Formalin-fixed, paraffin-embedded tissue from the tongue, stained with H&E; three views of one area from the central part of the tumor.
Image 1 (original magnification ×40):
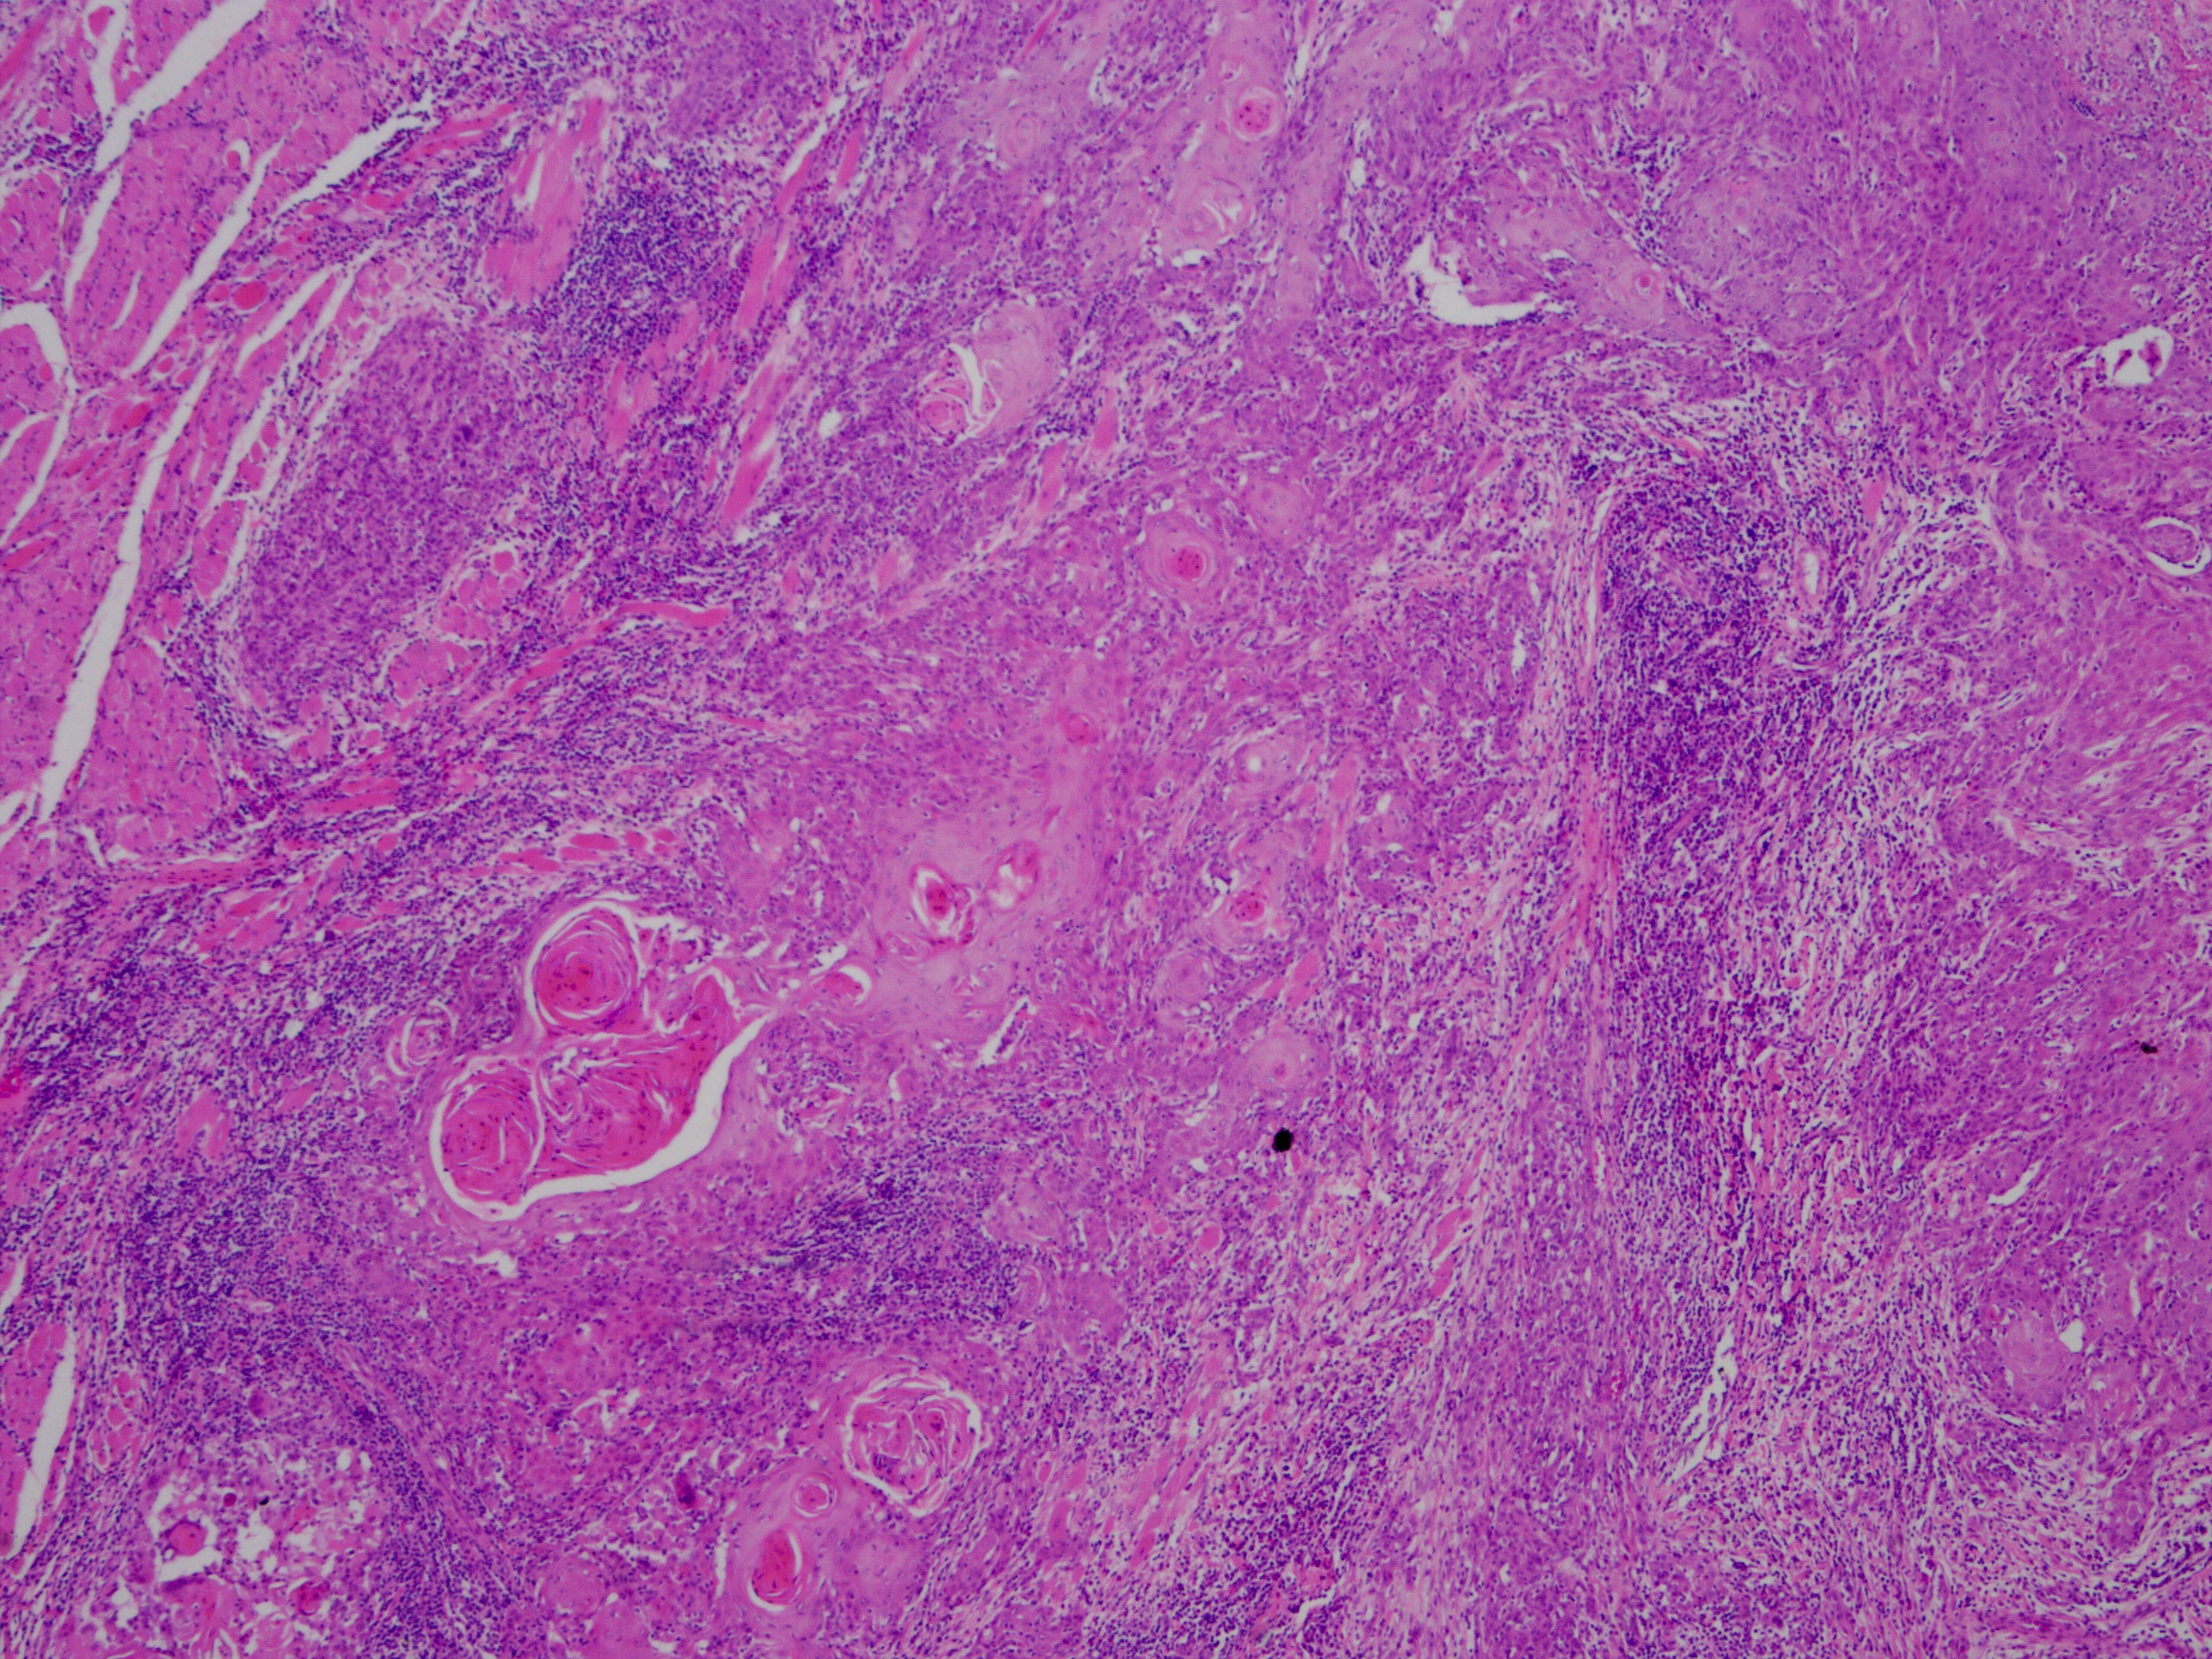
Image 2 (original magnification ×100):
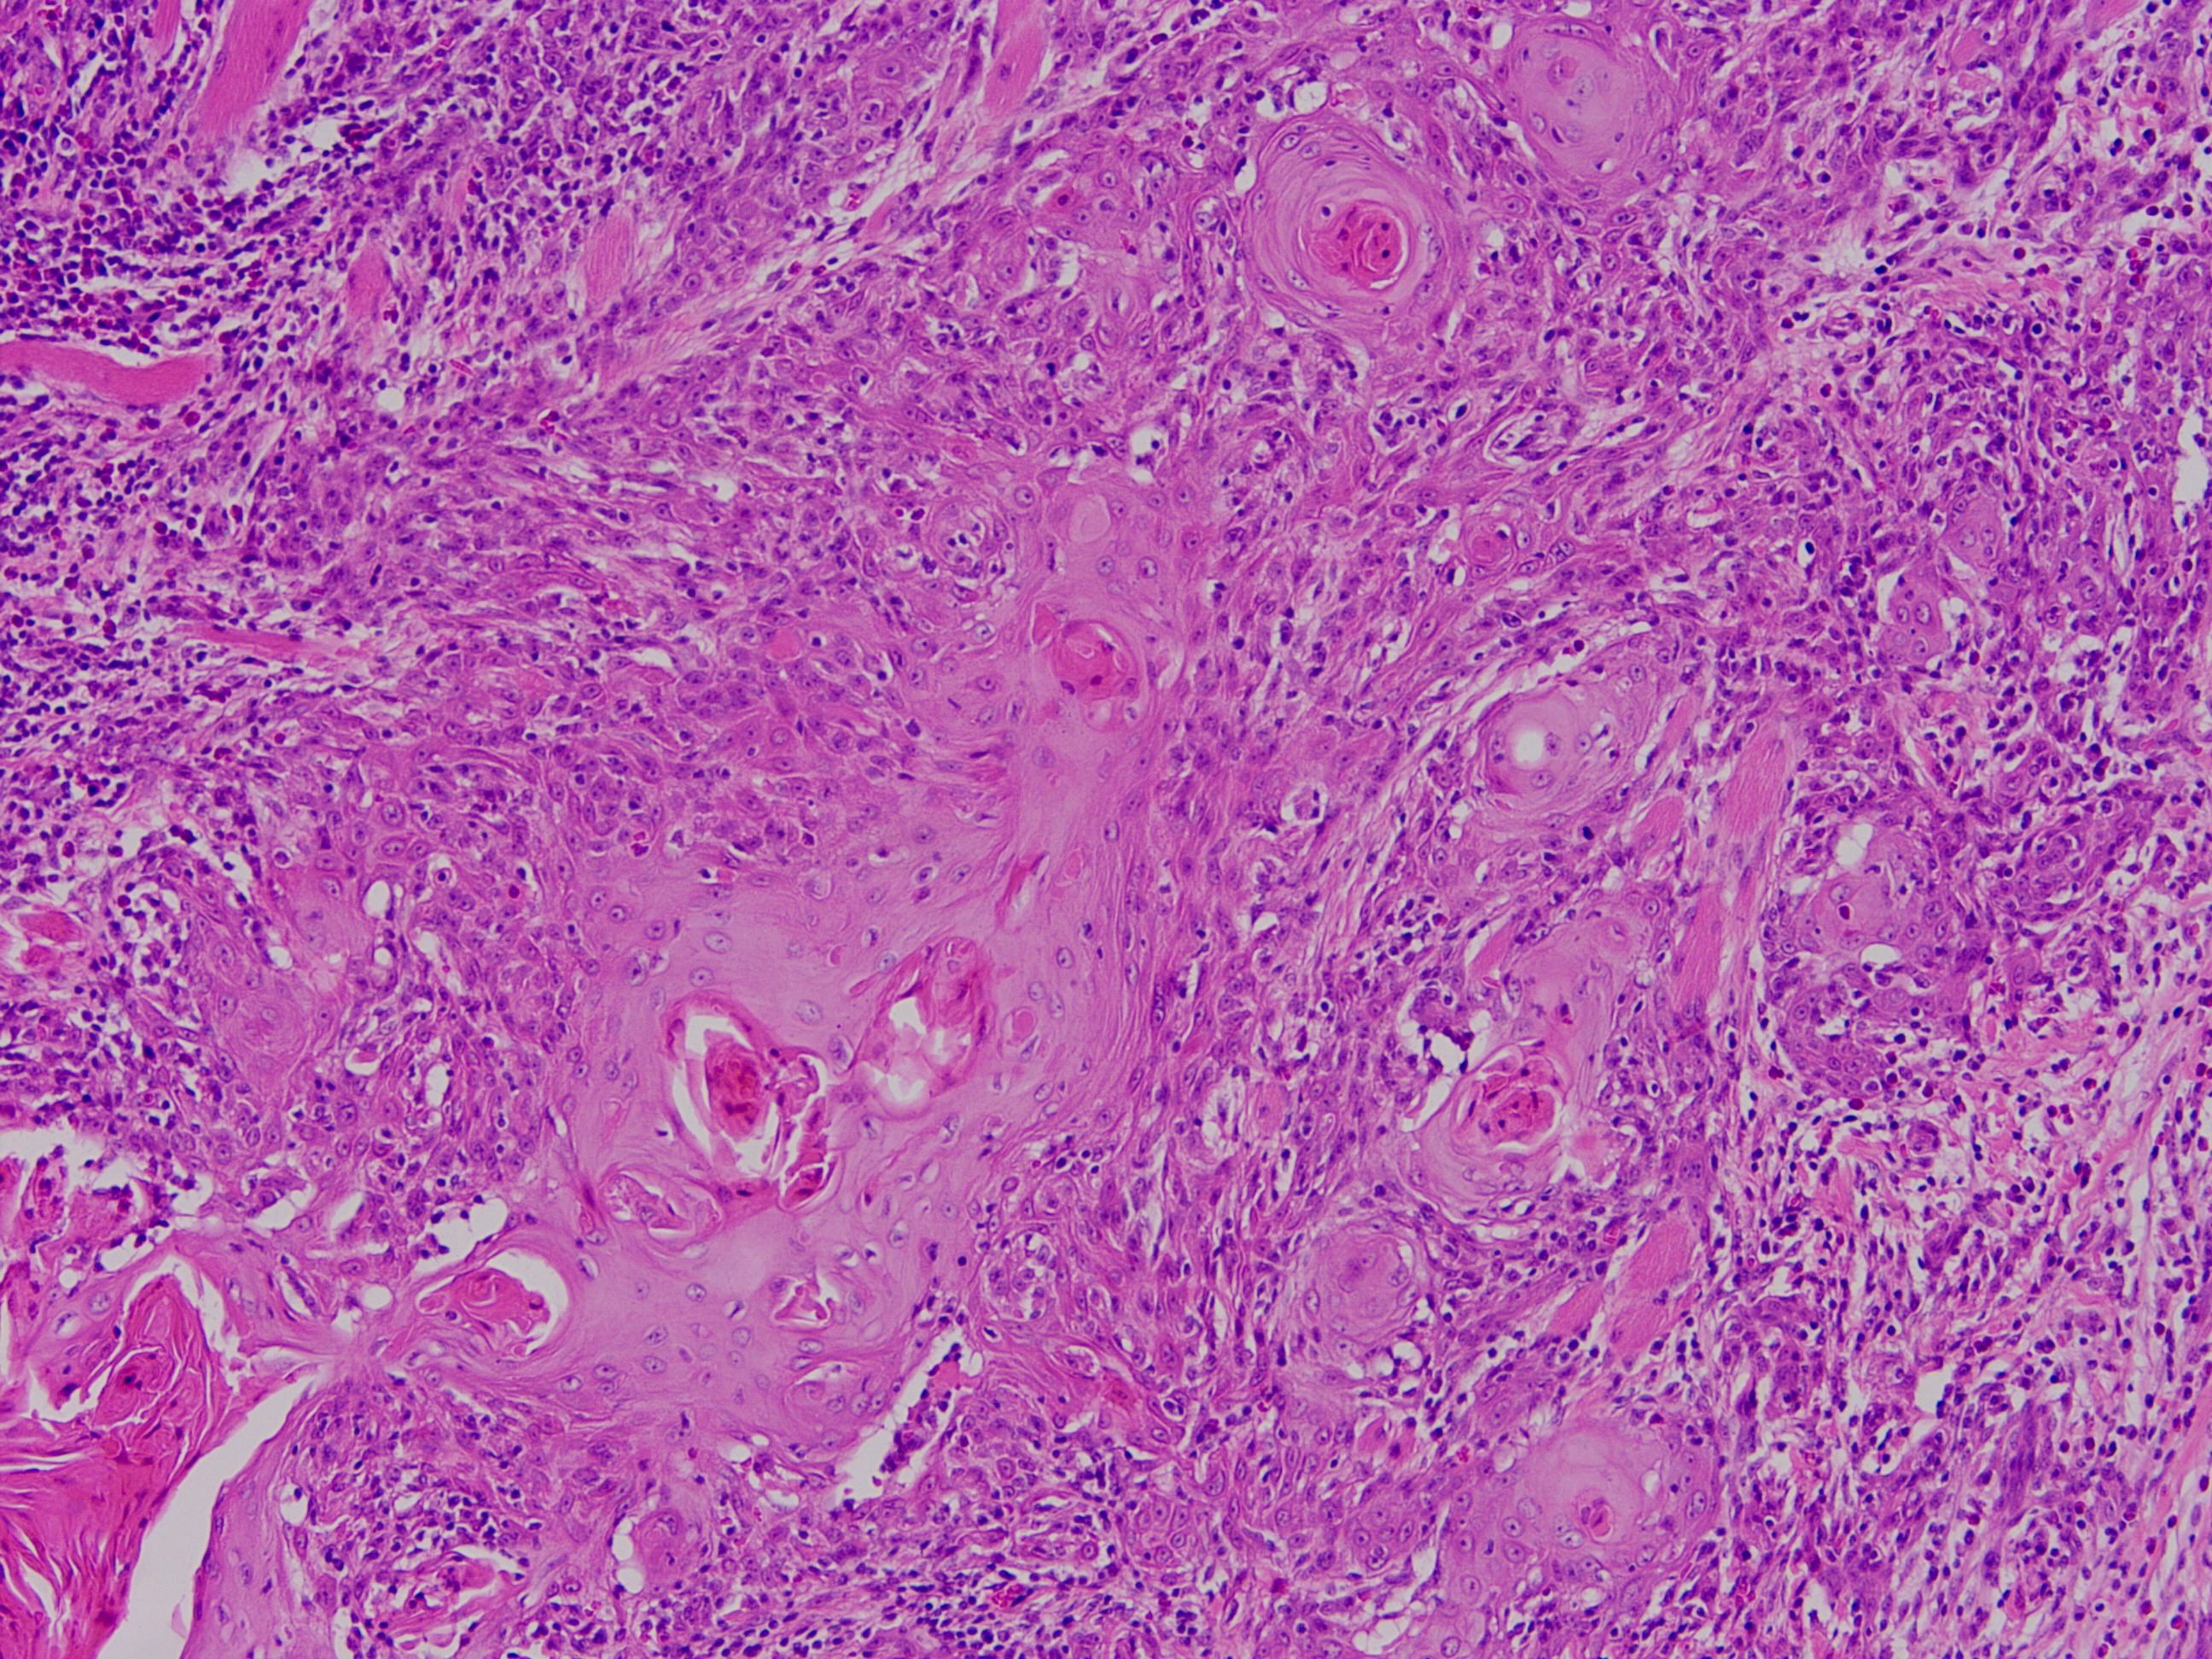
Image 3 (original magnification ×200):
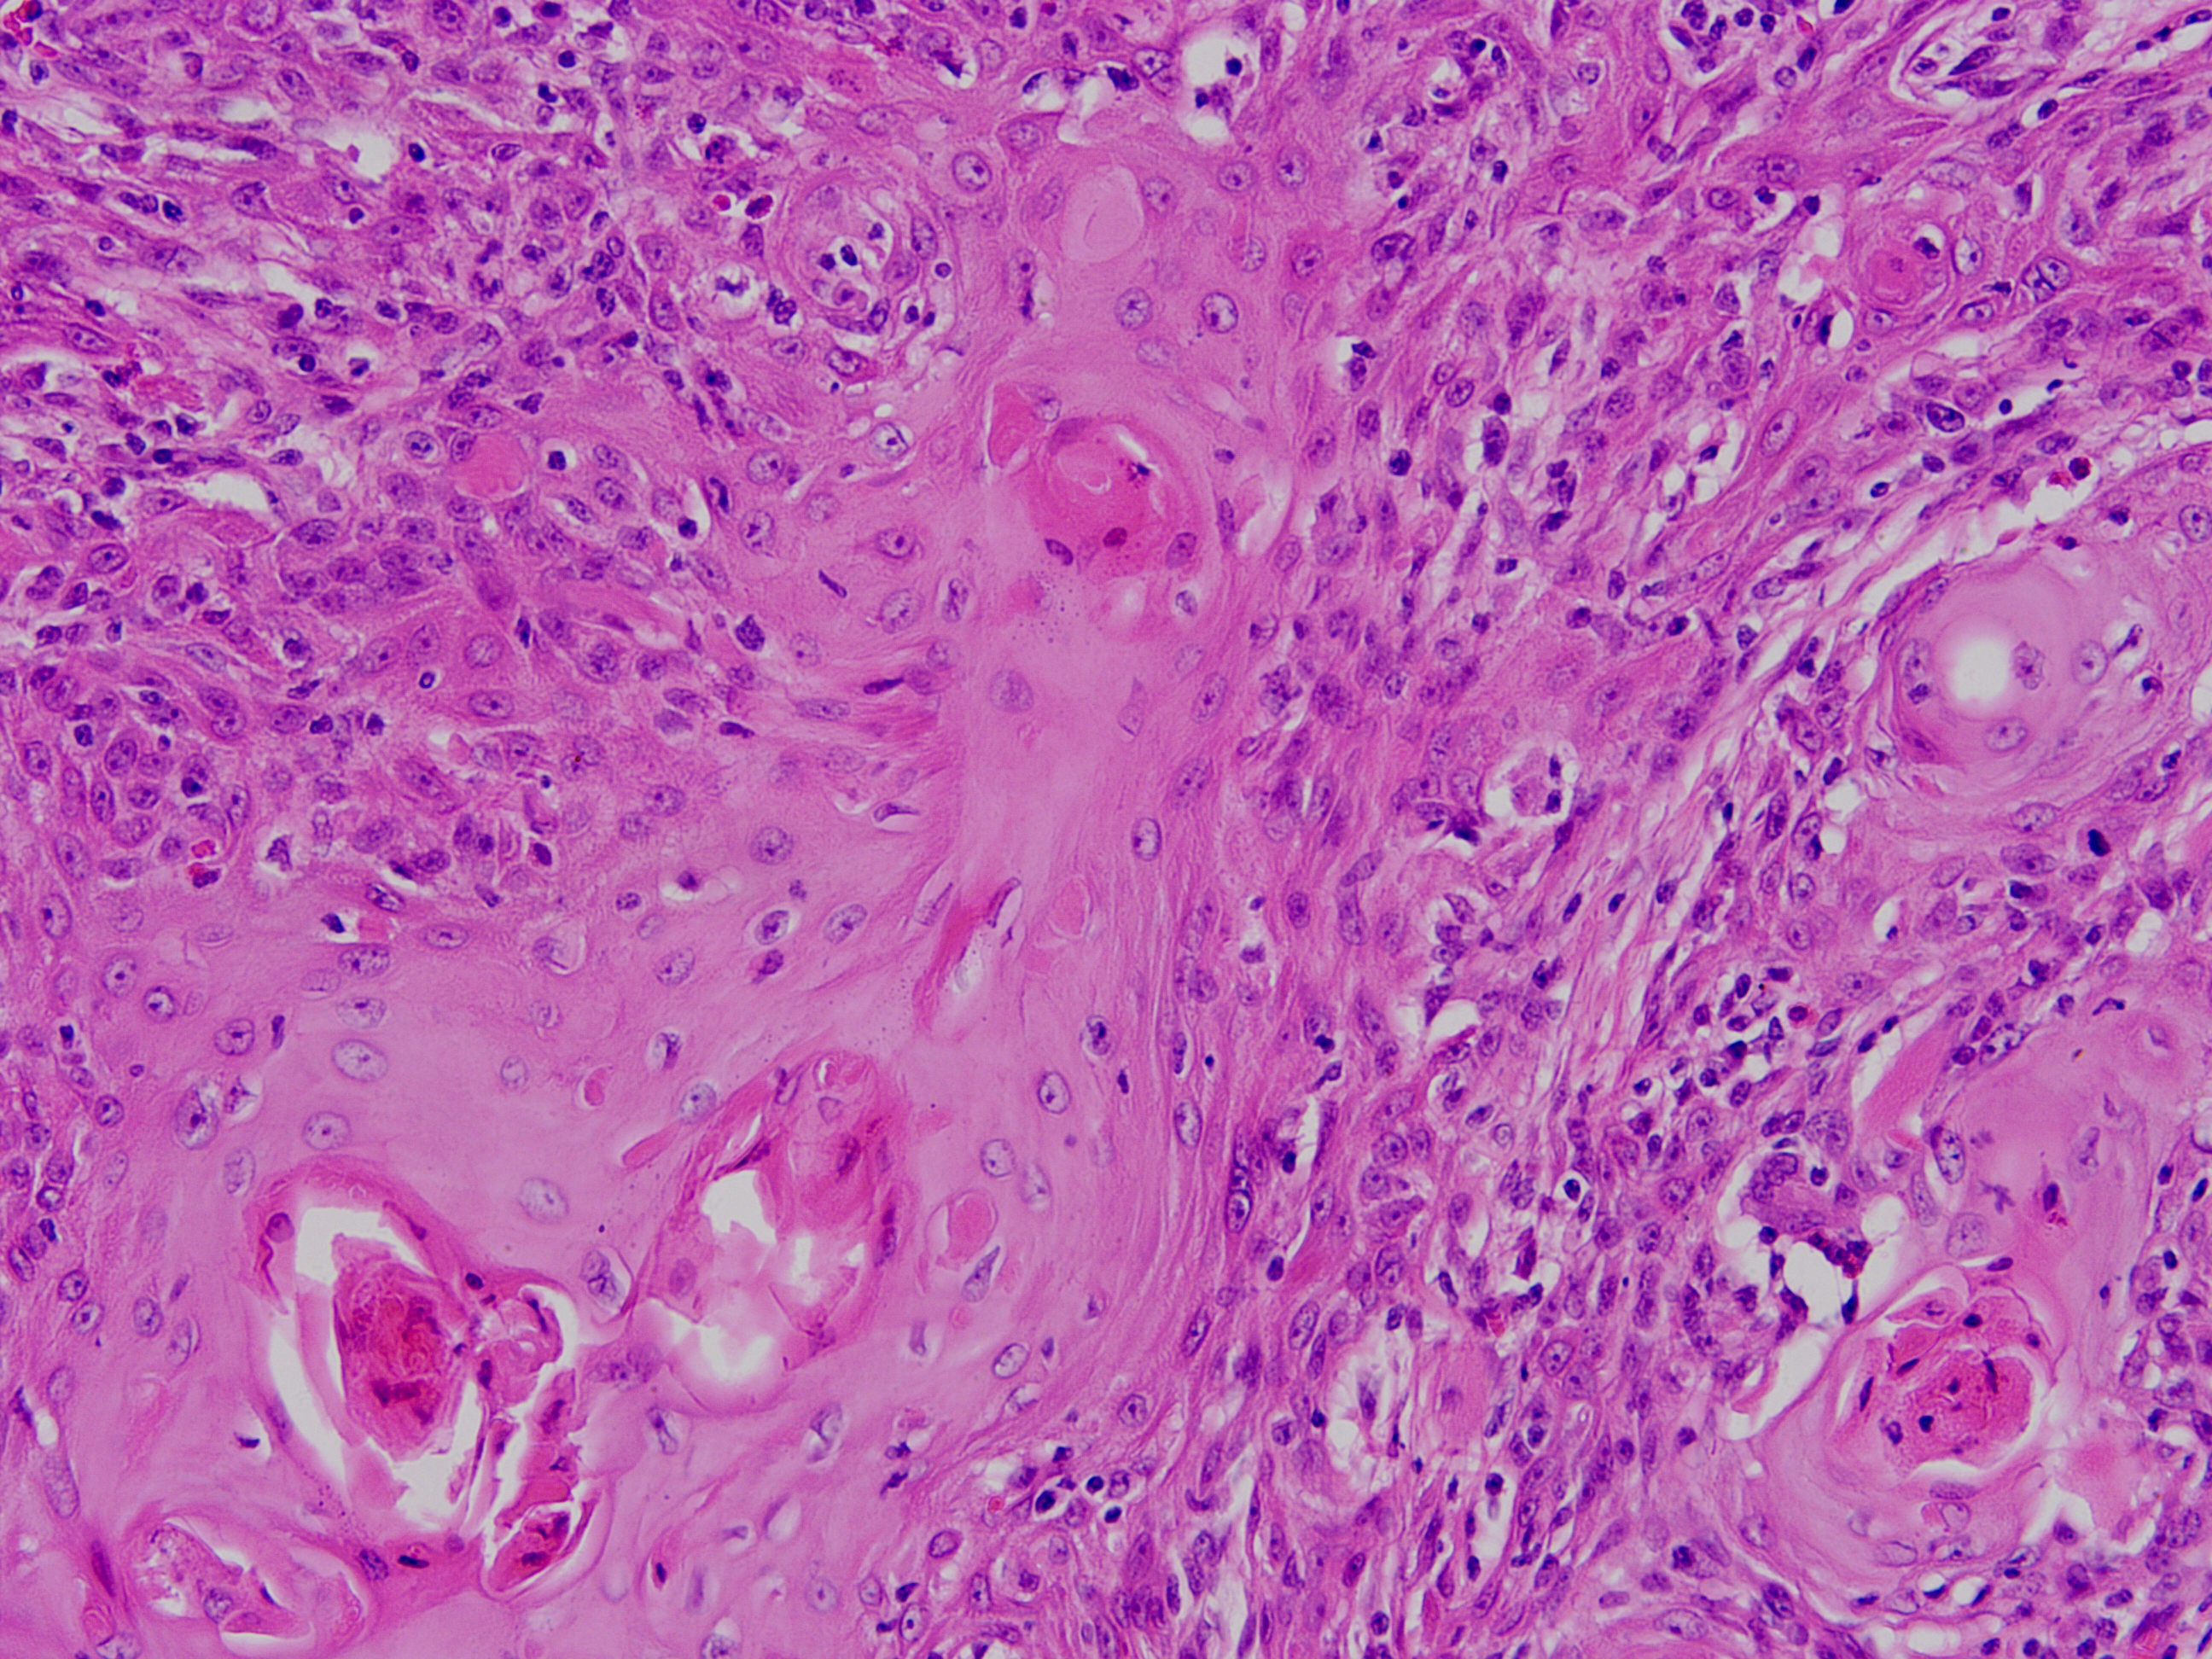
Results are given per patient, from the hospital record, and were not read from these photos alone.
The patient's tumor was reported as moderately differentiated oral squamous cell carcinoma. The record does not list intravascular tumor emboli, perineural invasion or regional lymph node metastasis. The resection margin was recorded as negative.